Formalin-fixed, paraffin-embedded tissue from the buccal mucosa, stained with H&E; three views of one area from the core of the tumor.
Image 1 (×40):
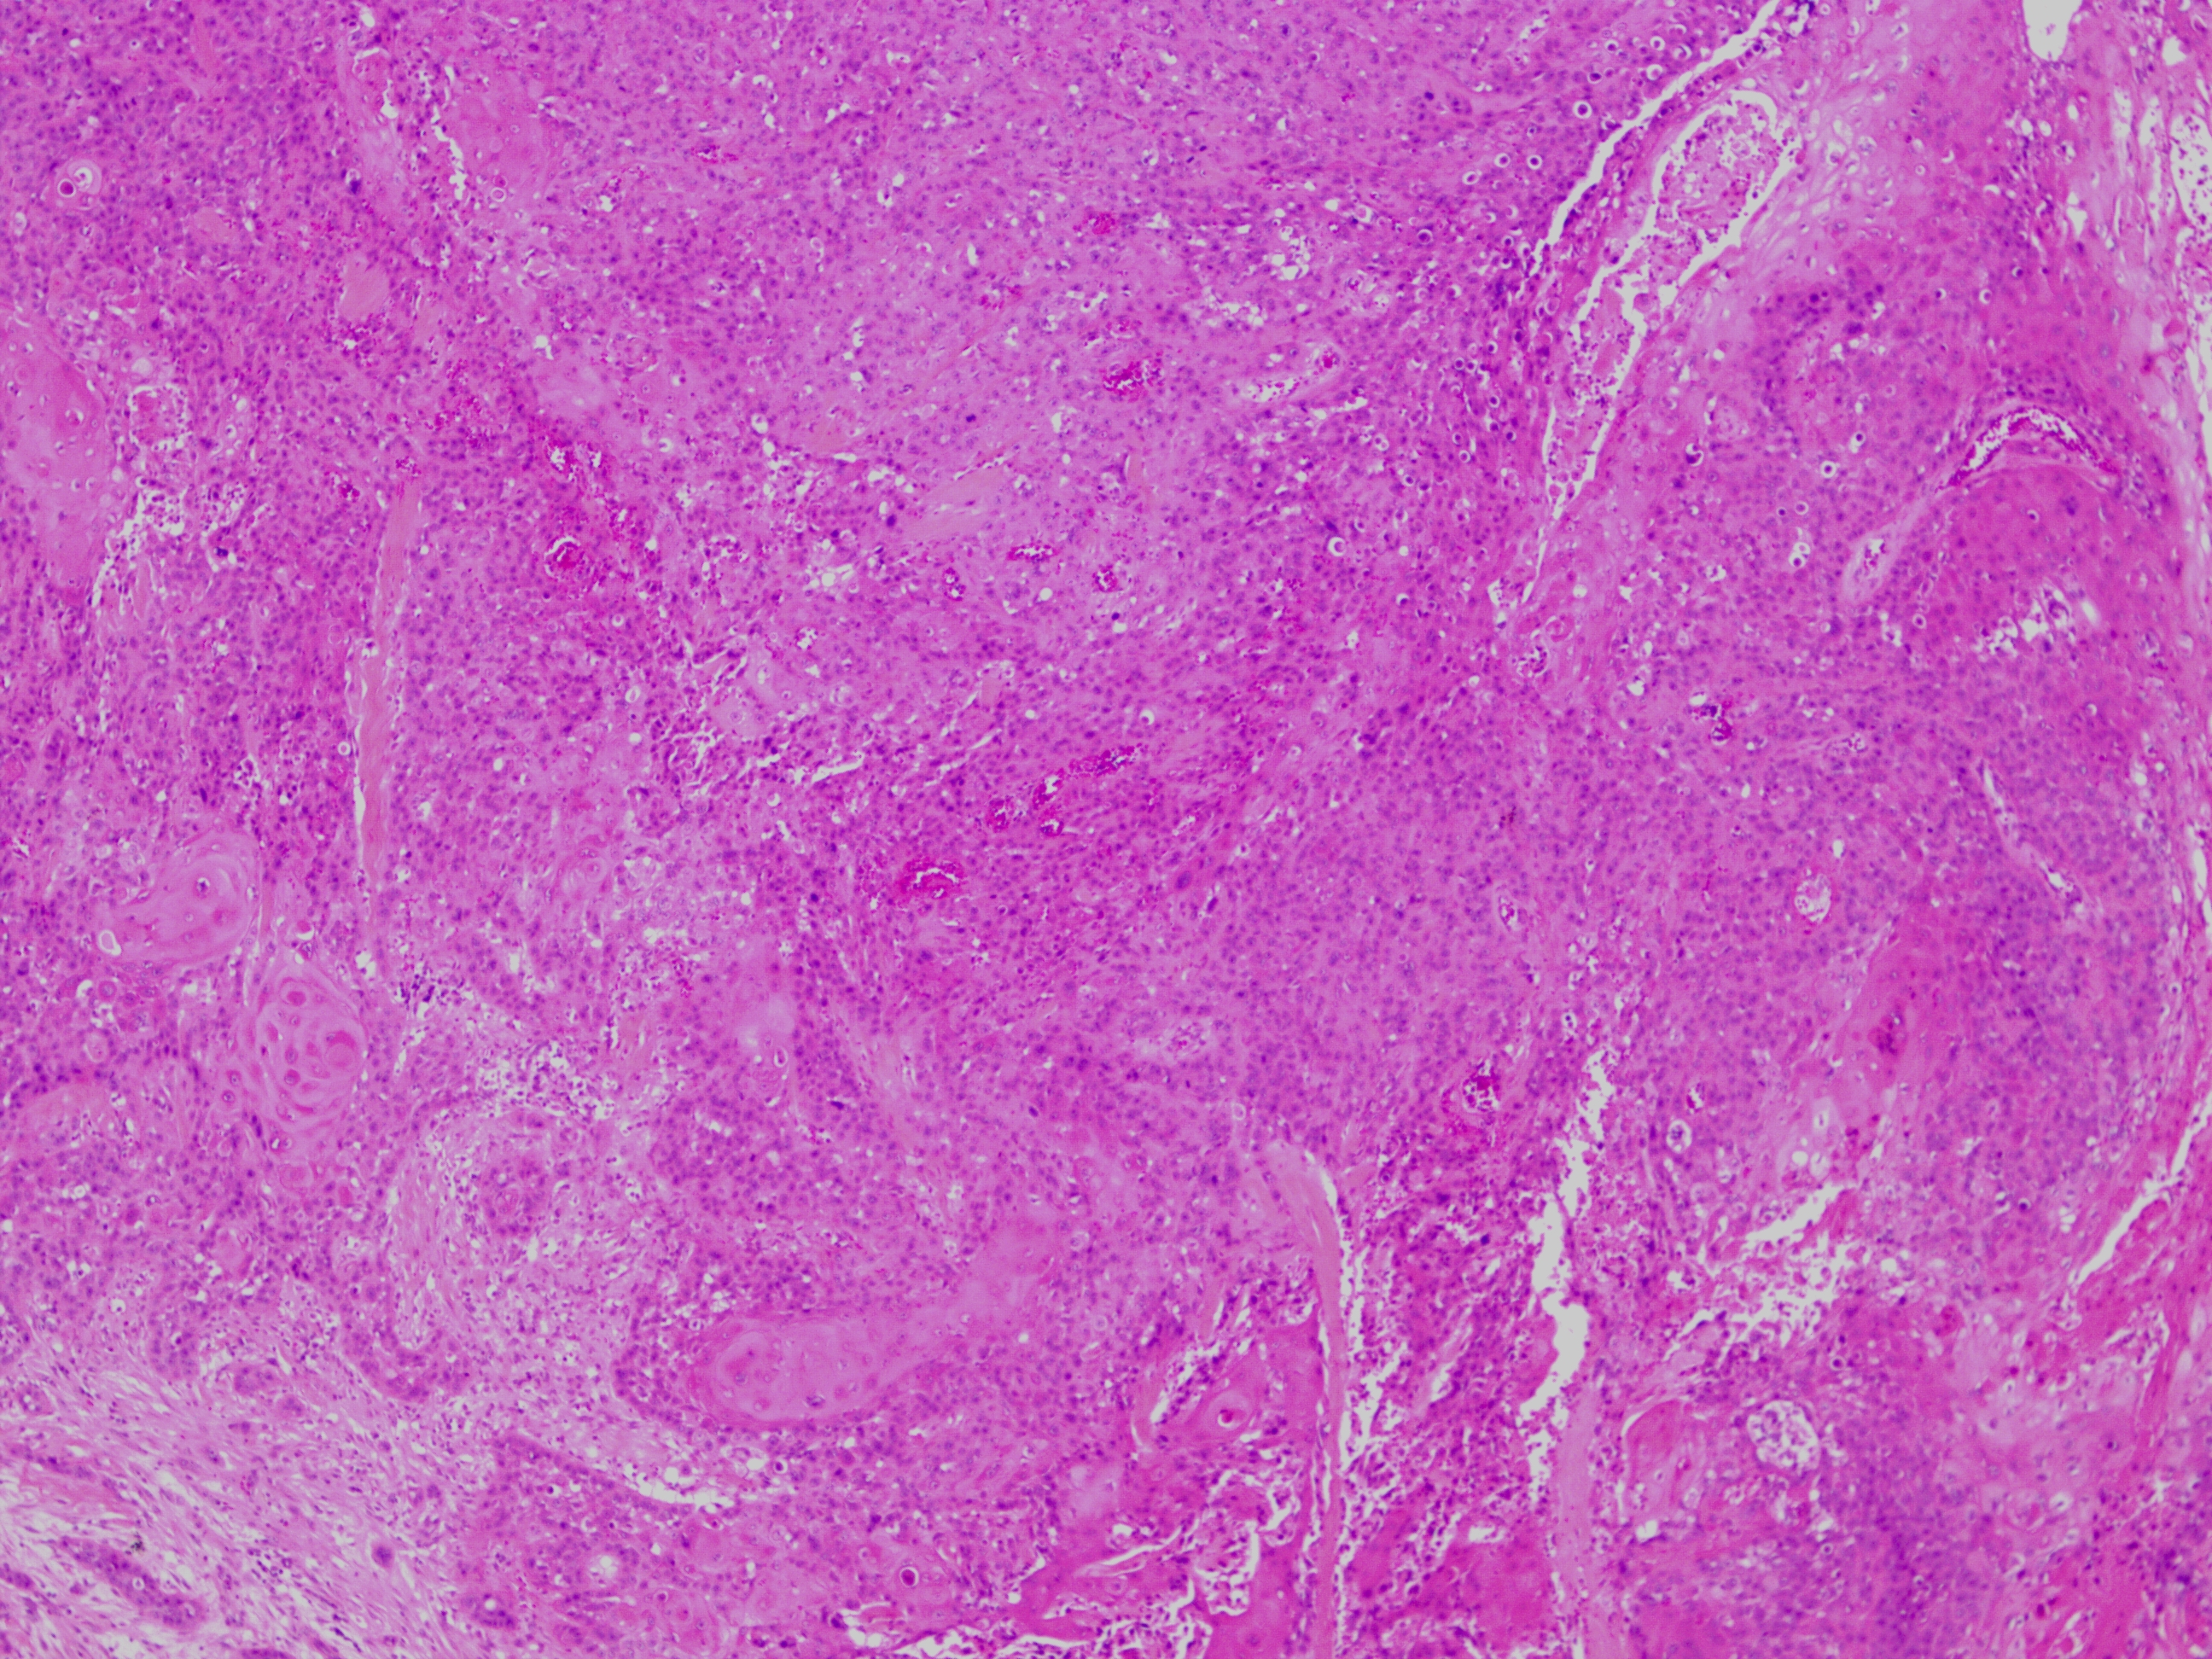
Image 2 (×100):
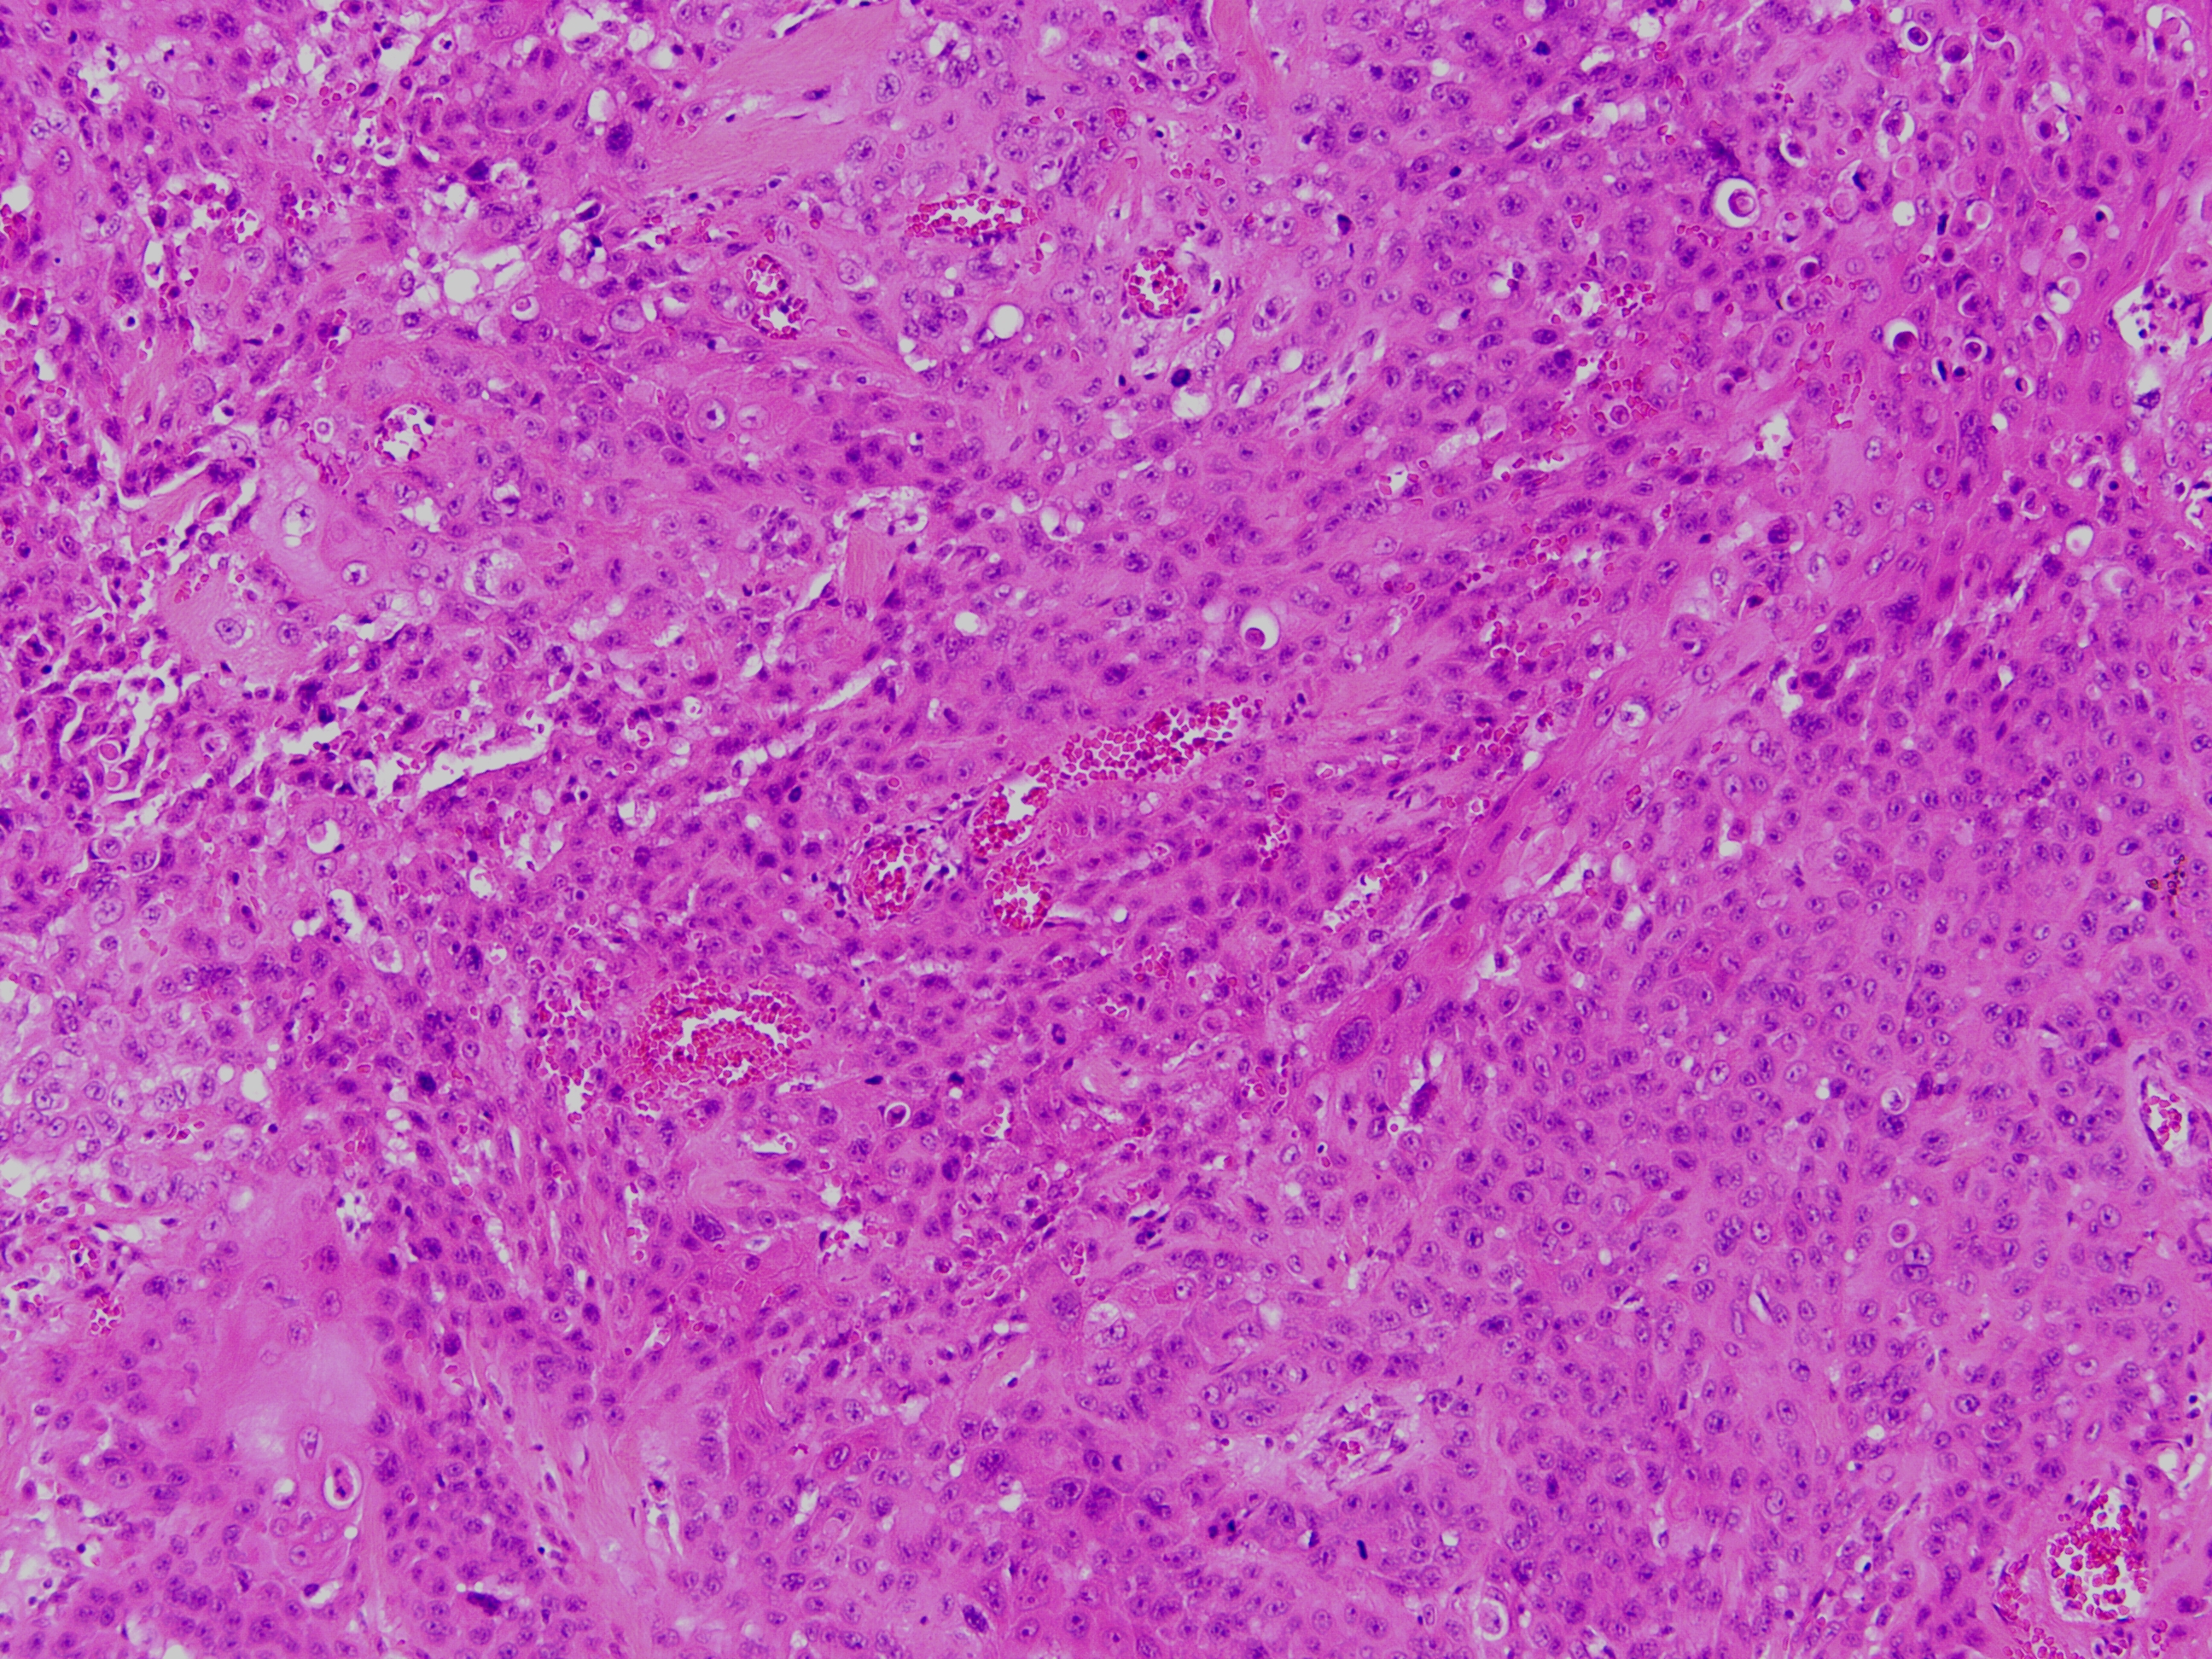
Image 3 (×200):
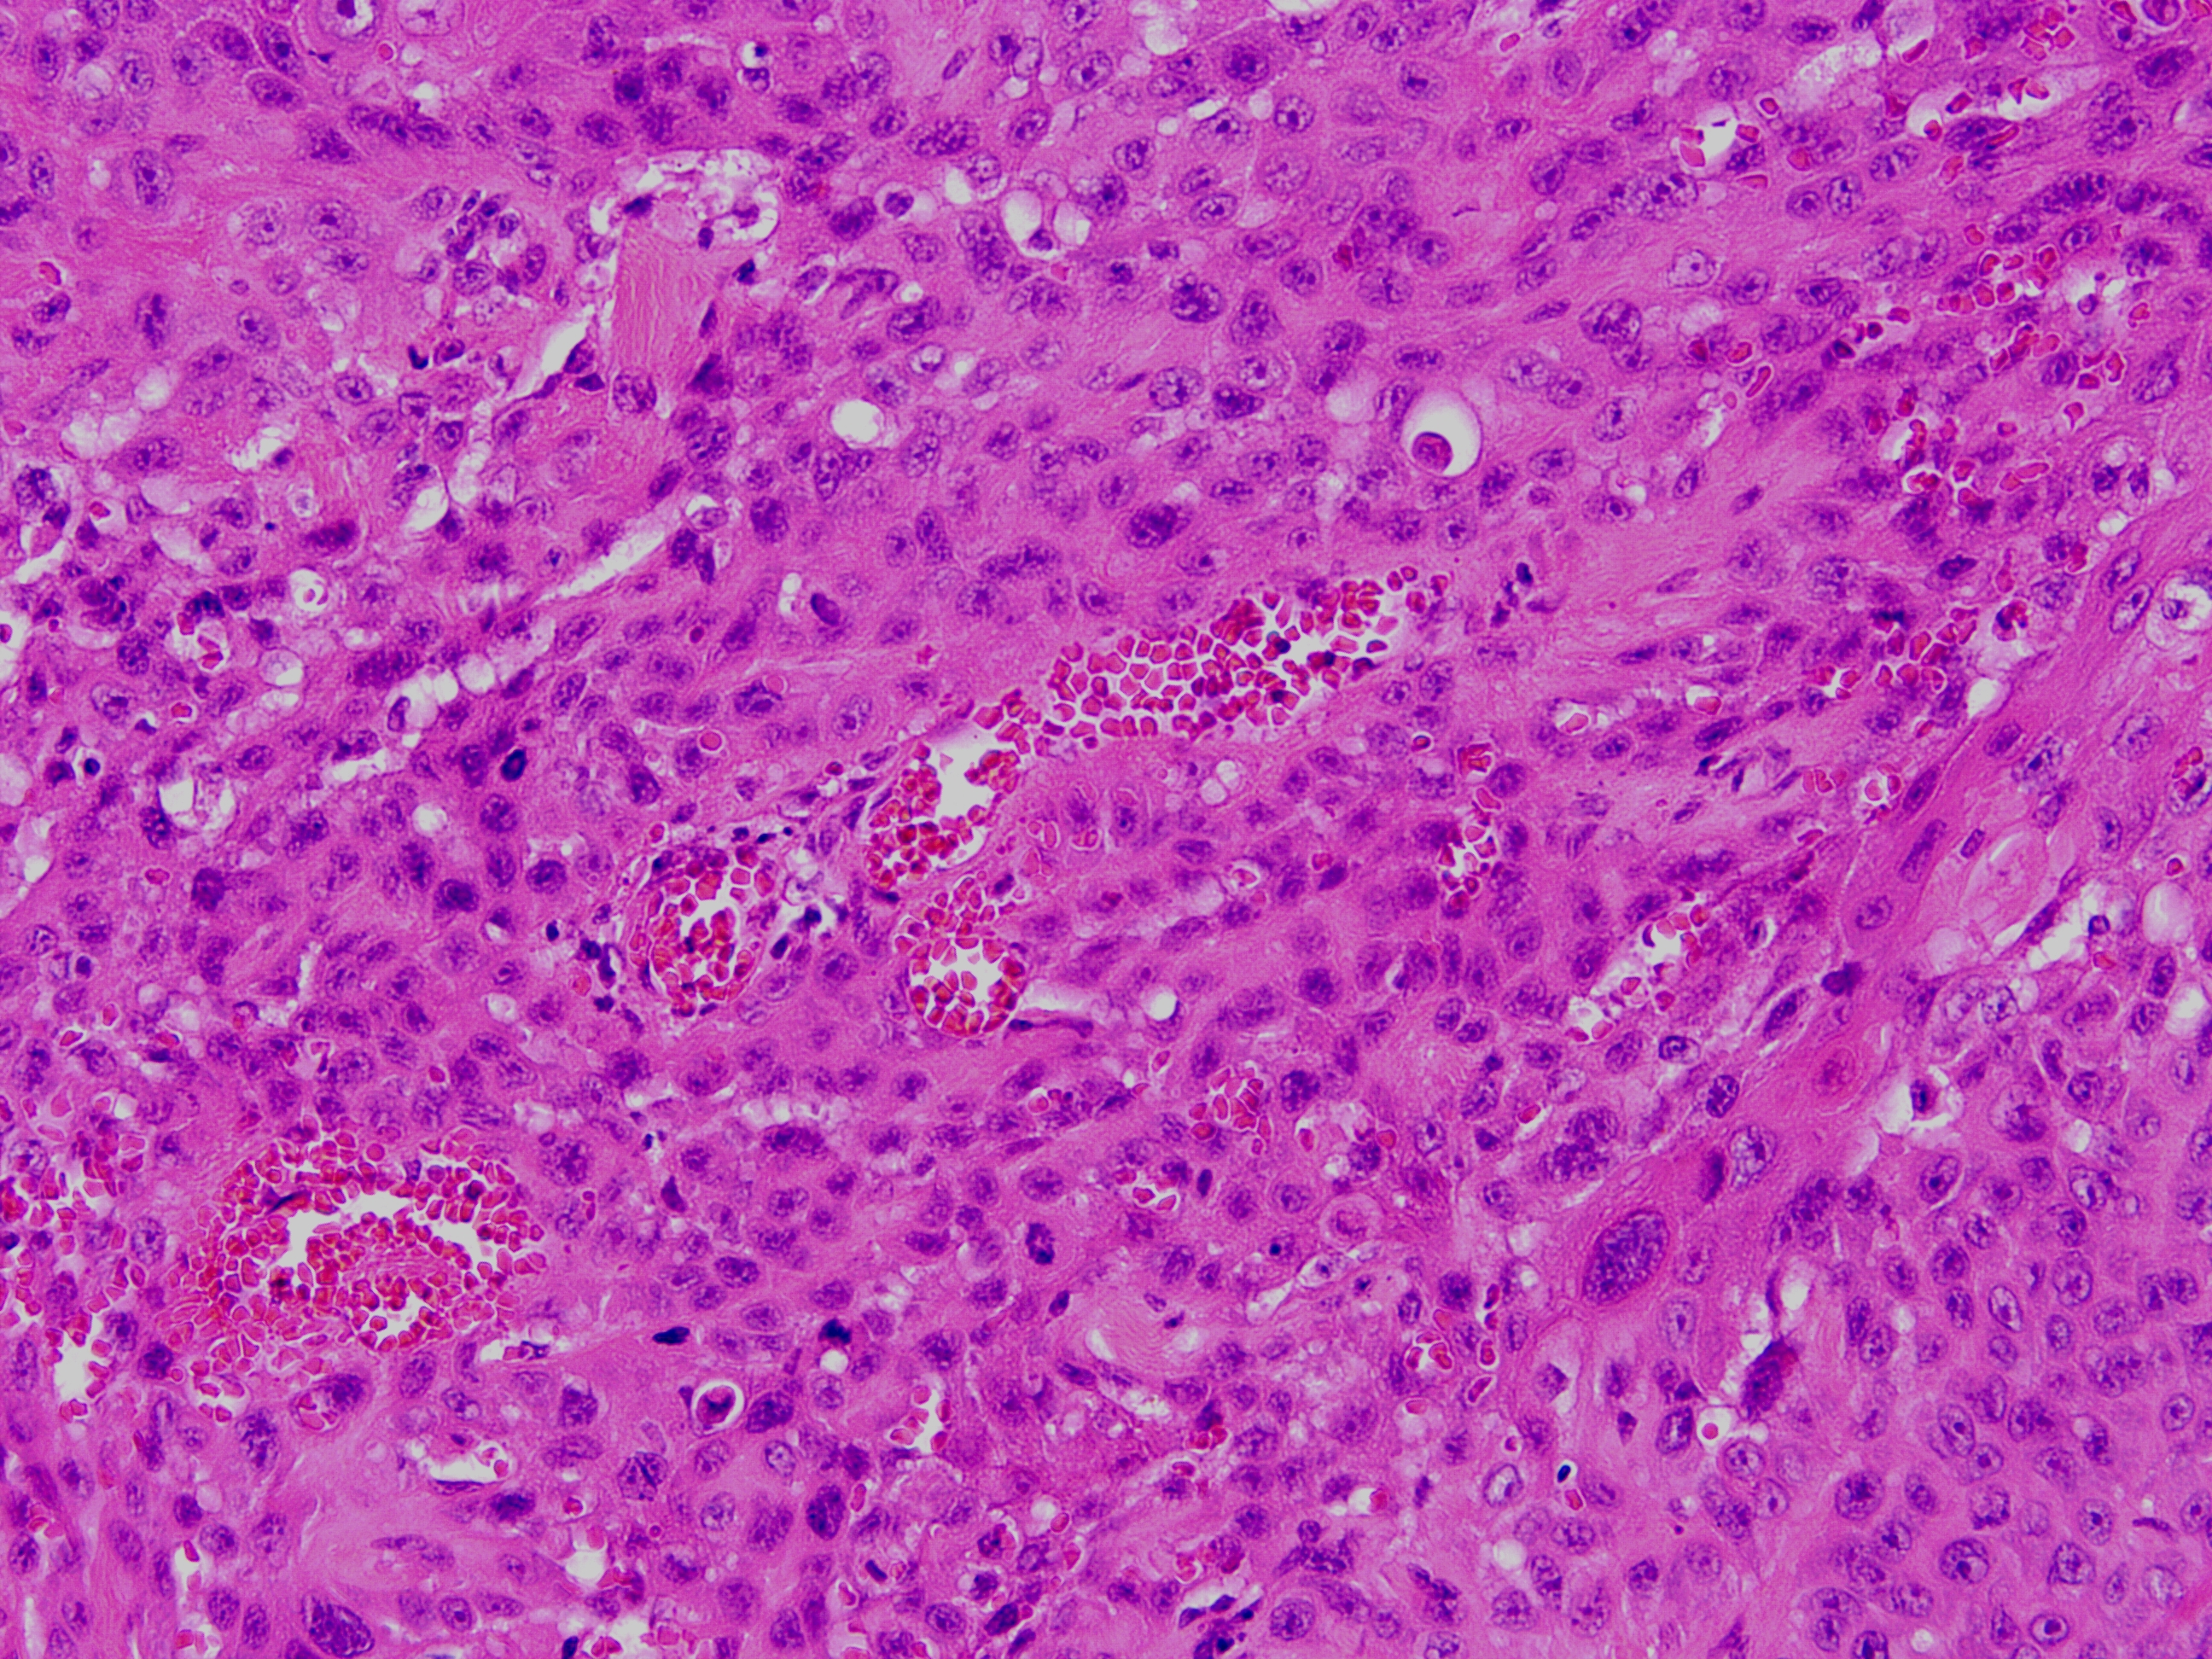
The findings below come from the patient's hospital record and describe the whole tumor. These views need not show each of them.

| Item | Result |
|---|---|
| Diagnosis | squamous cell carcinoma |
| Histologic grade | moderately differentiated |
| Intravascular tumor emboli | none recorded |
| Perineural invasion (PNI) | none recorded |
| Metastasis to head and neck lymph nodes | none recorded |
| Surgical margin | negative |